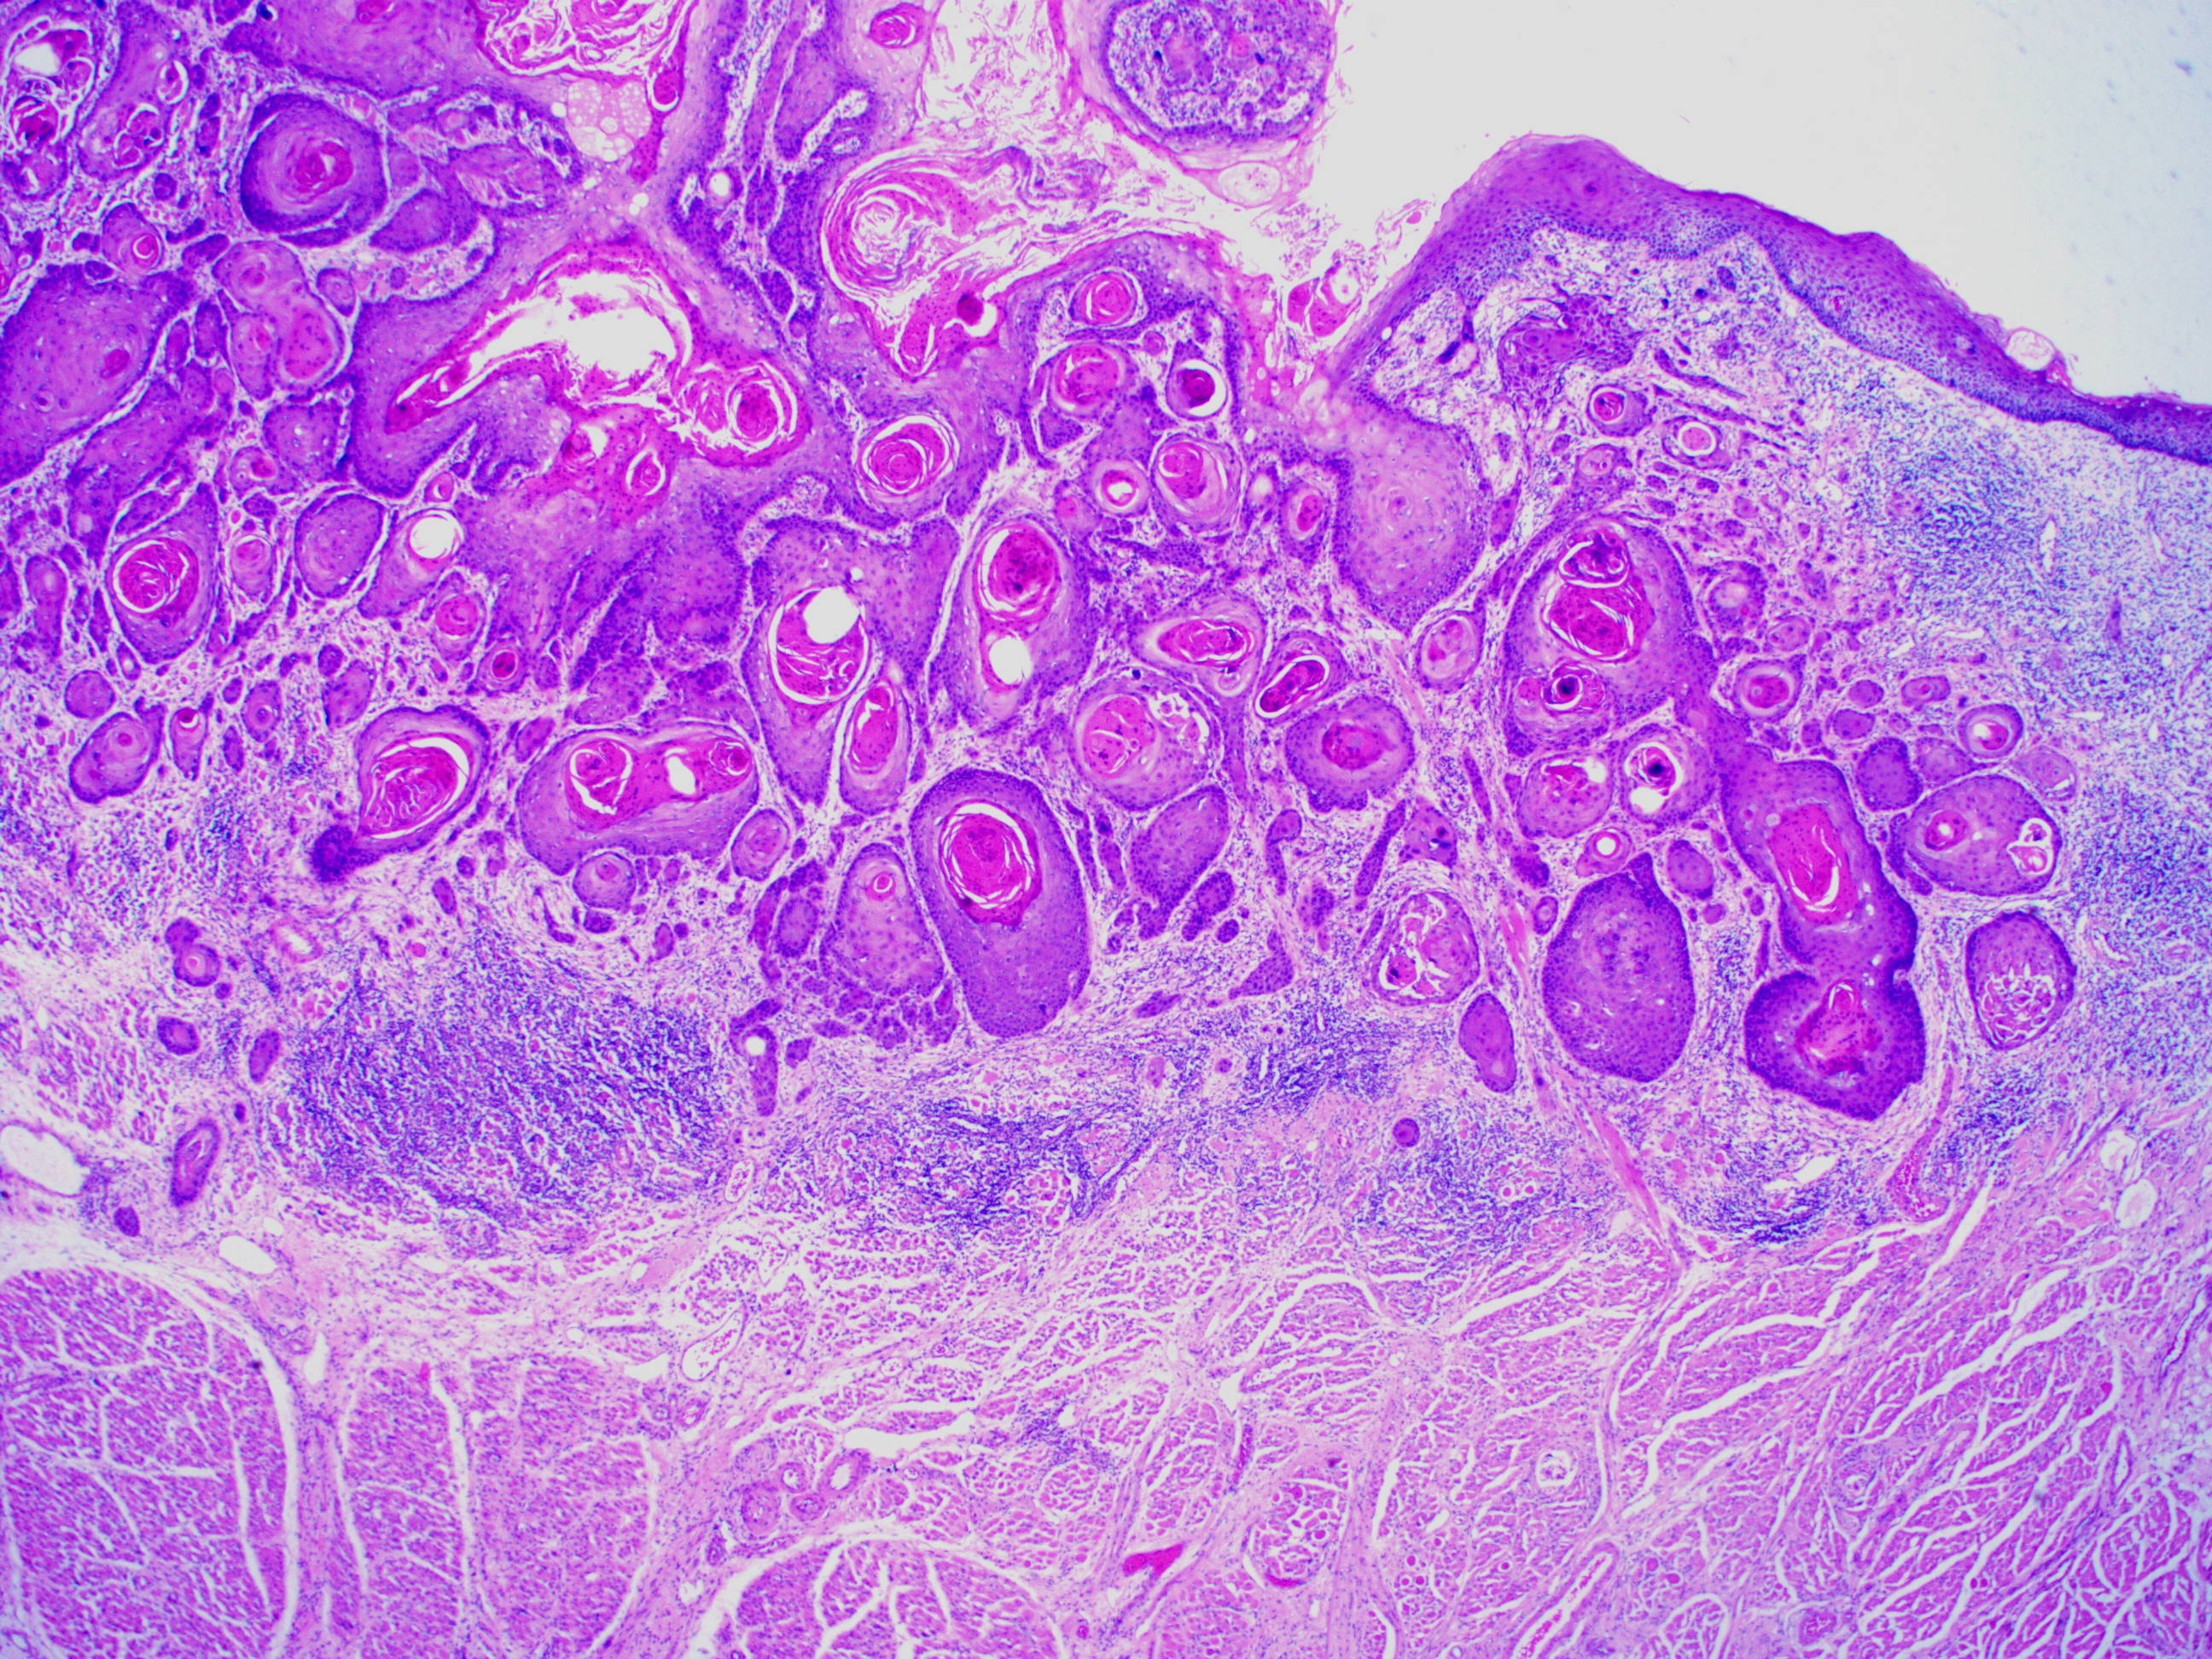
Figure 1. H&E, original magnification x20.
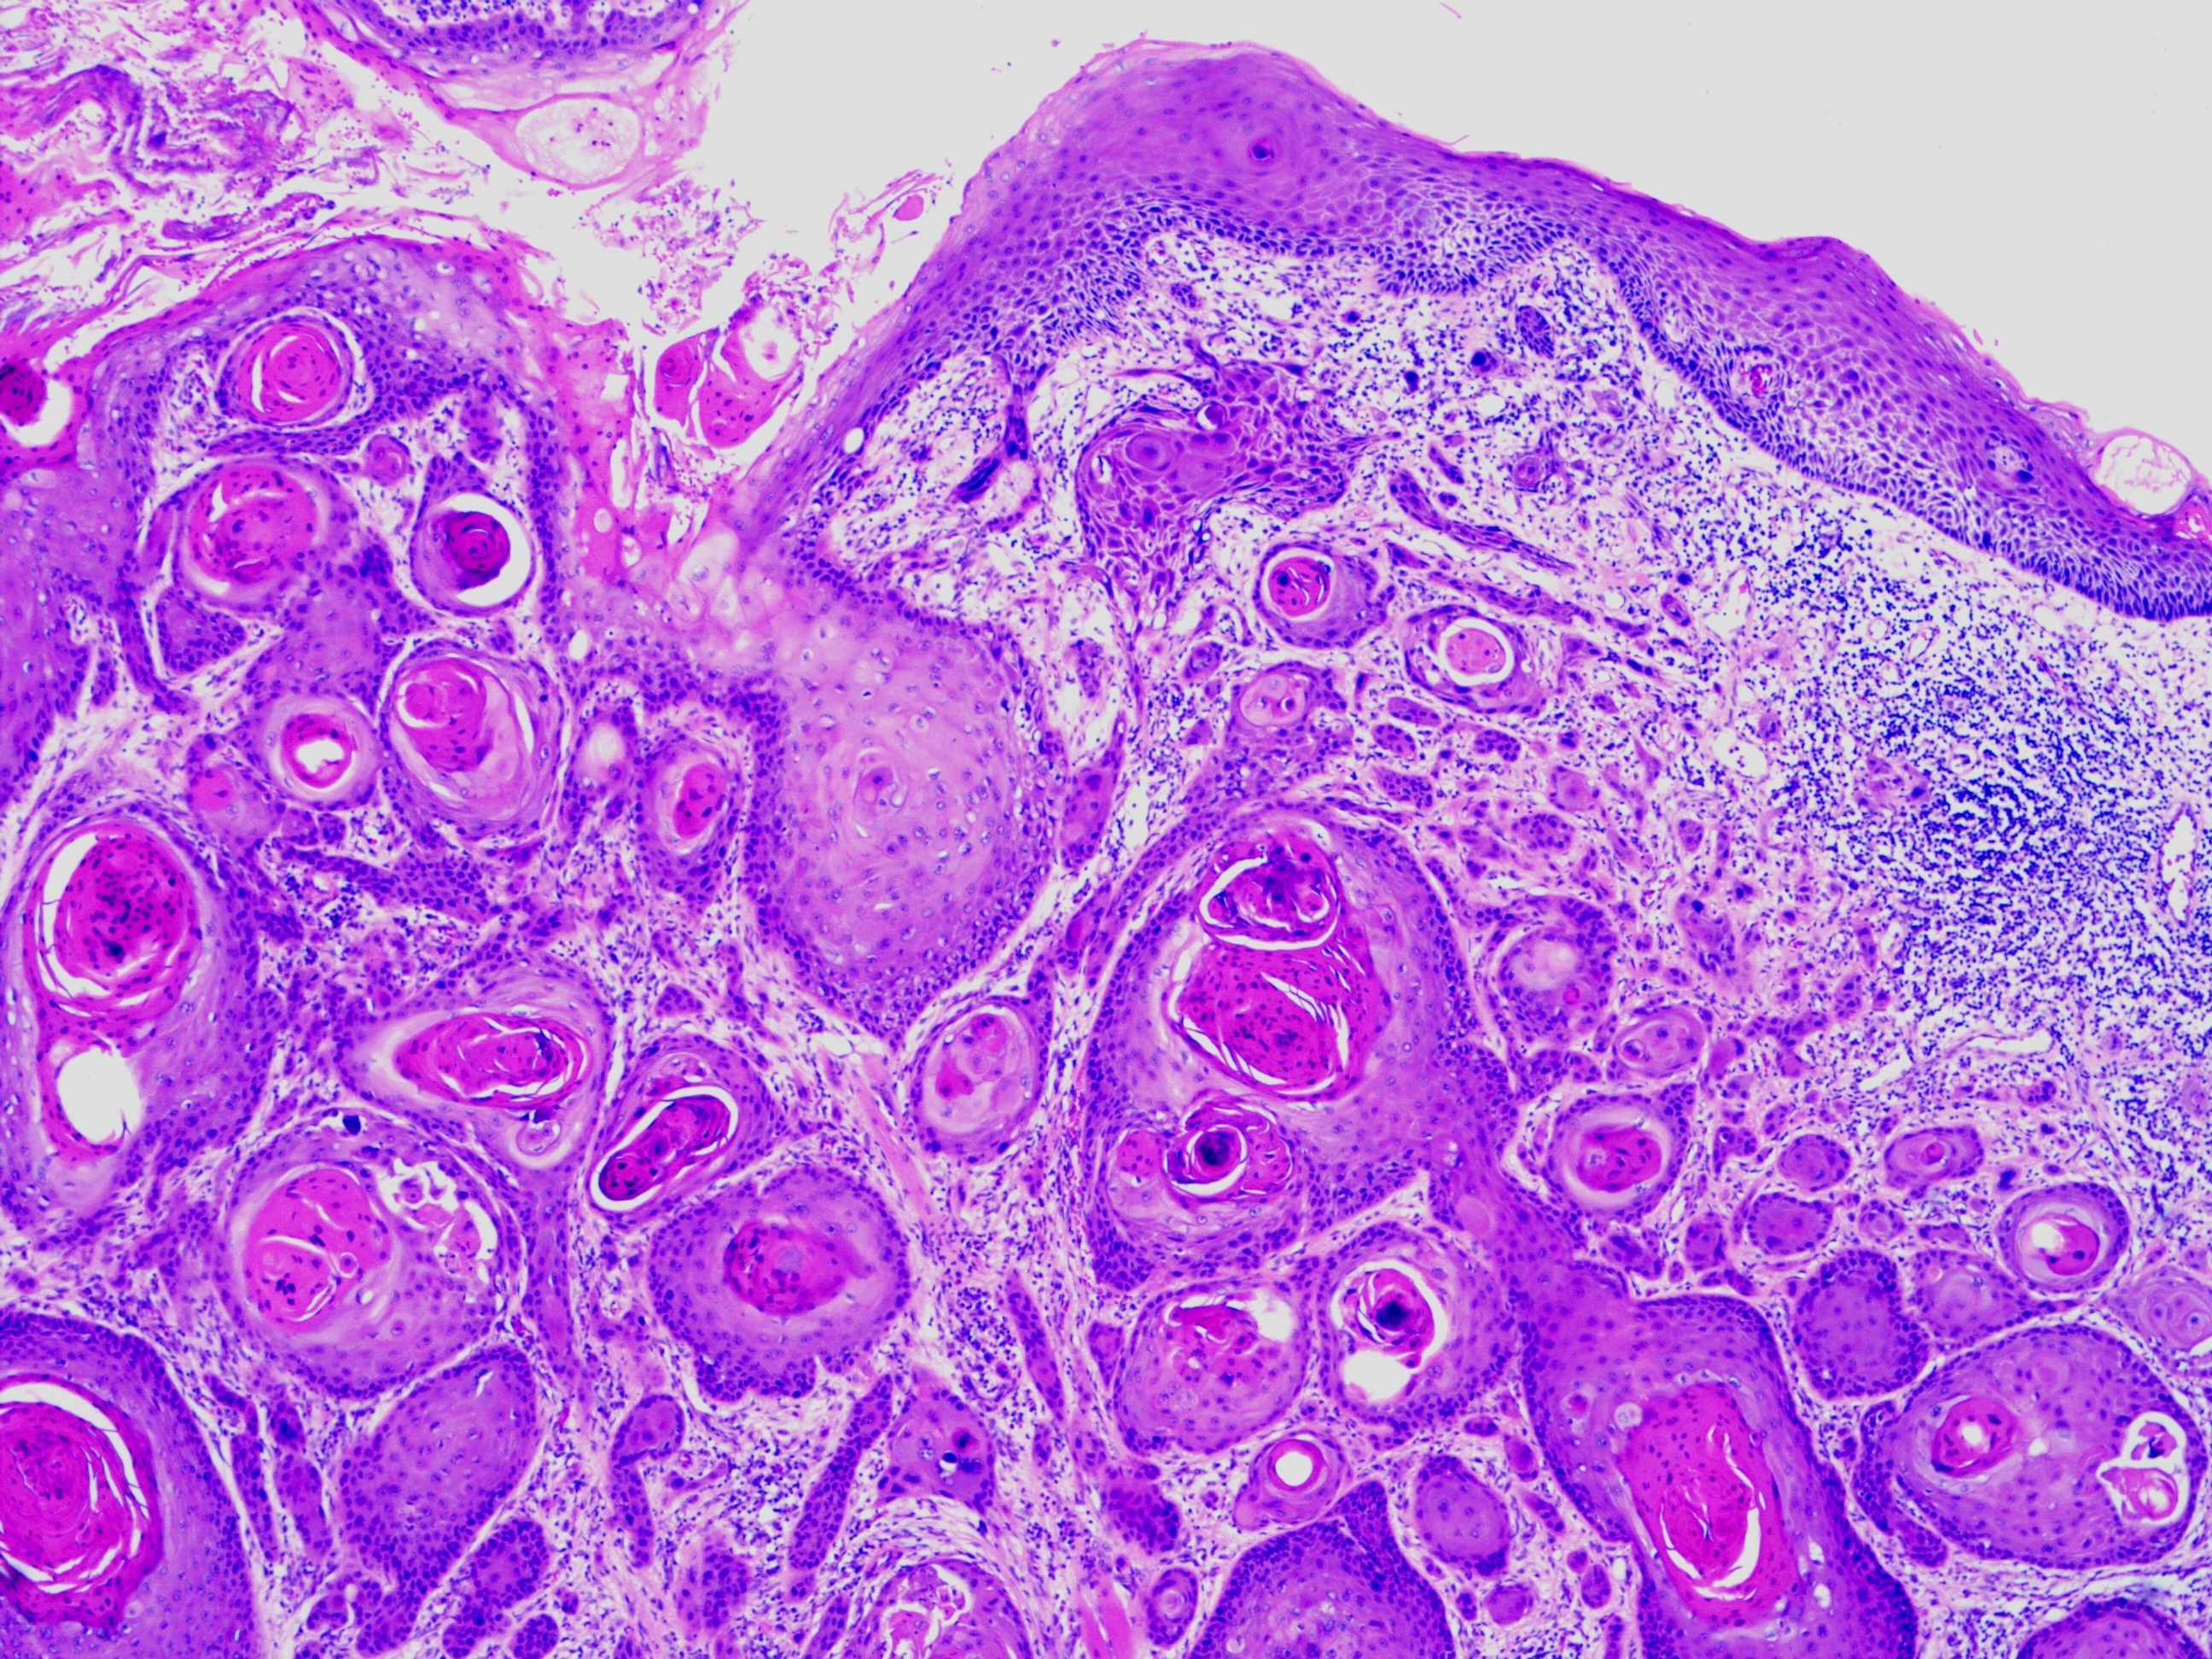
Figure 2. H&E, original magnification x40.
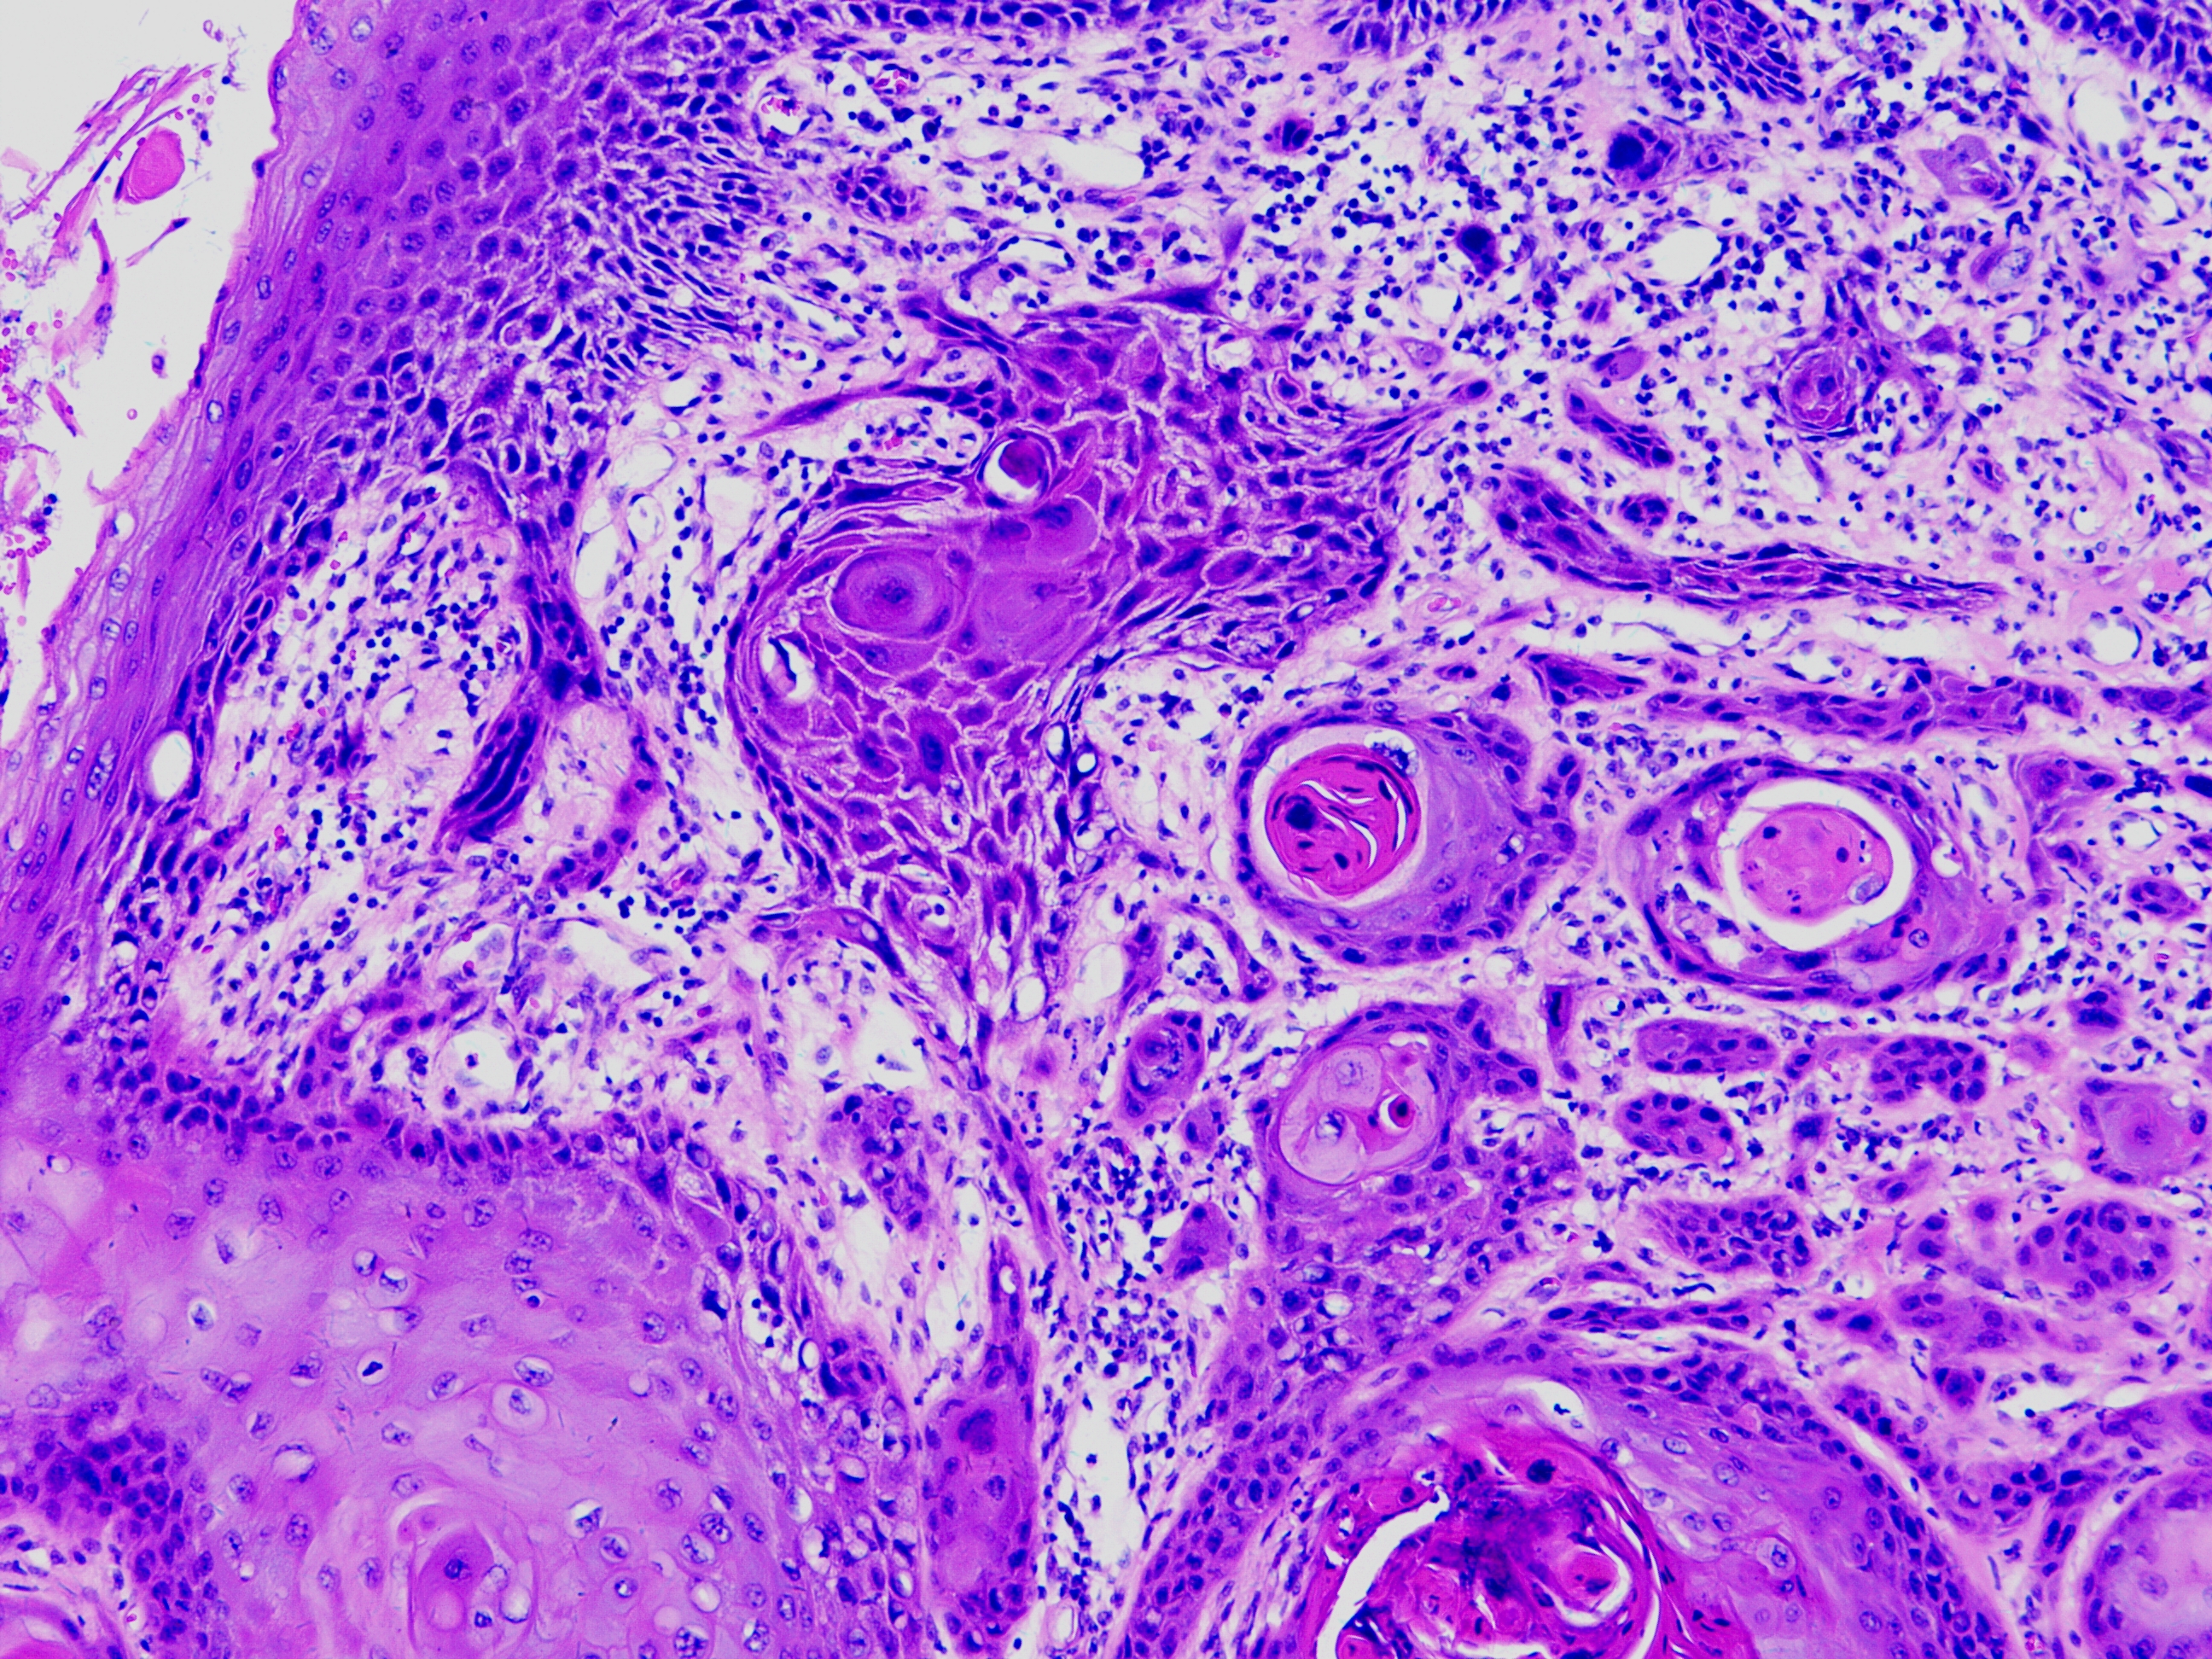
Figure 3. H&E, original magnification x100.
Three microscope photos: a lesion removed from the gingiva or jaw, stained with H&E, showing the tumor.
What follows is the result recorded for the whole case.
Pathology gave a diagnosis of squamous cell carcinoma, moderately differentiated.